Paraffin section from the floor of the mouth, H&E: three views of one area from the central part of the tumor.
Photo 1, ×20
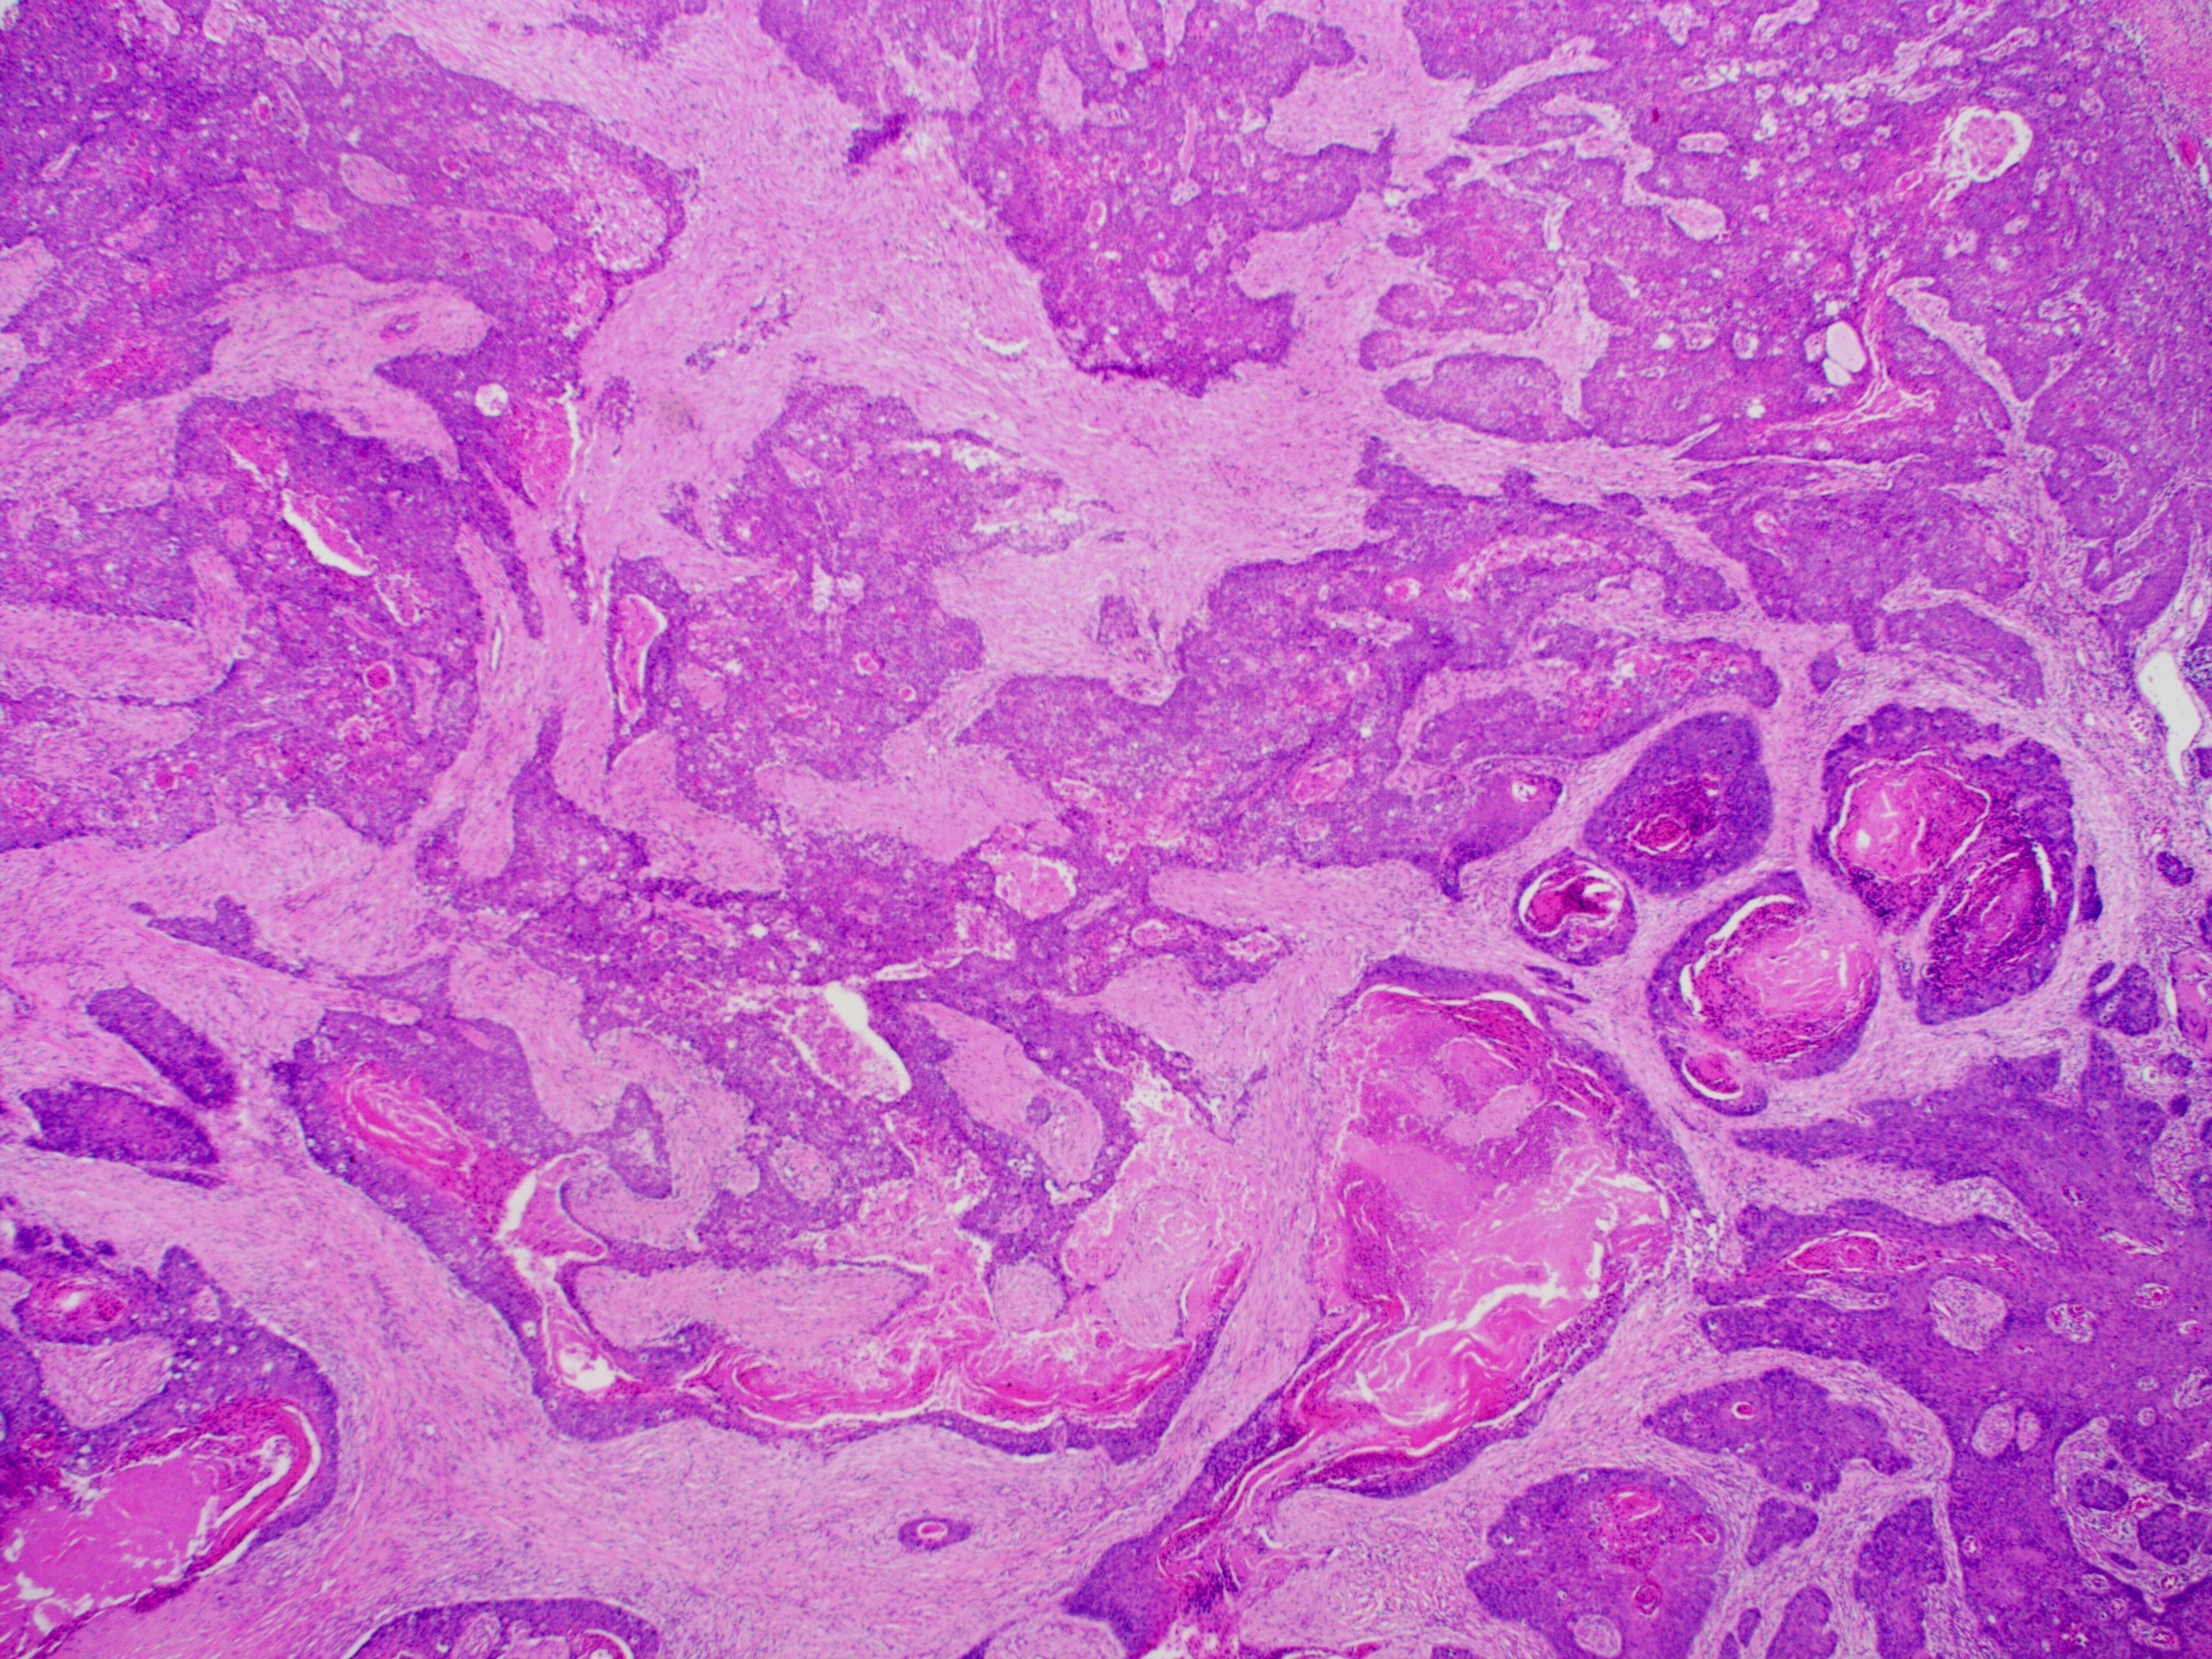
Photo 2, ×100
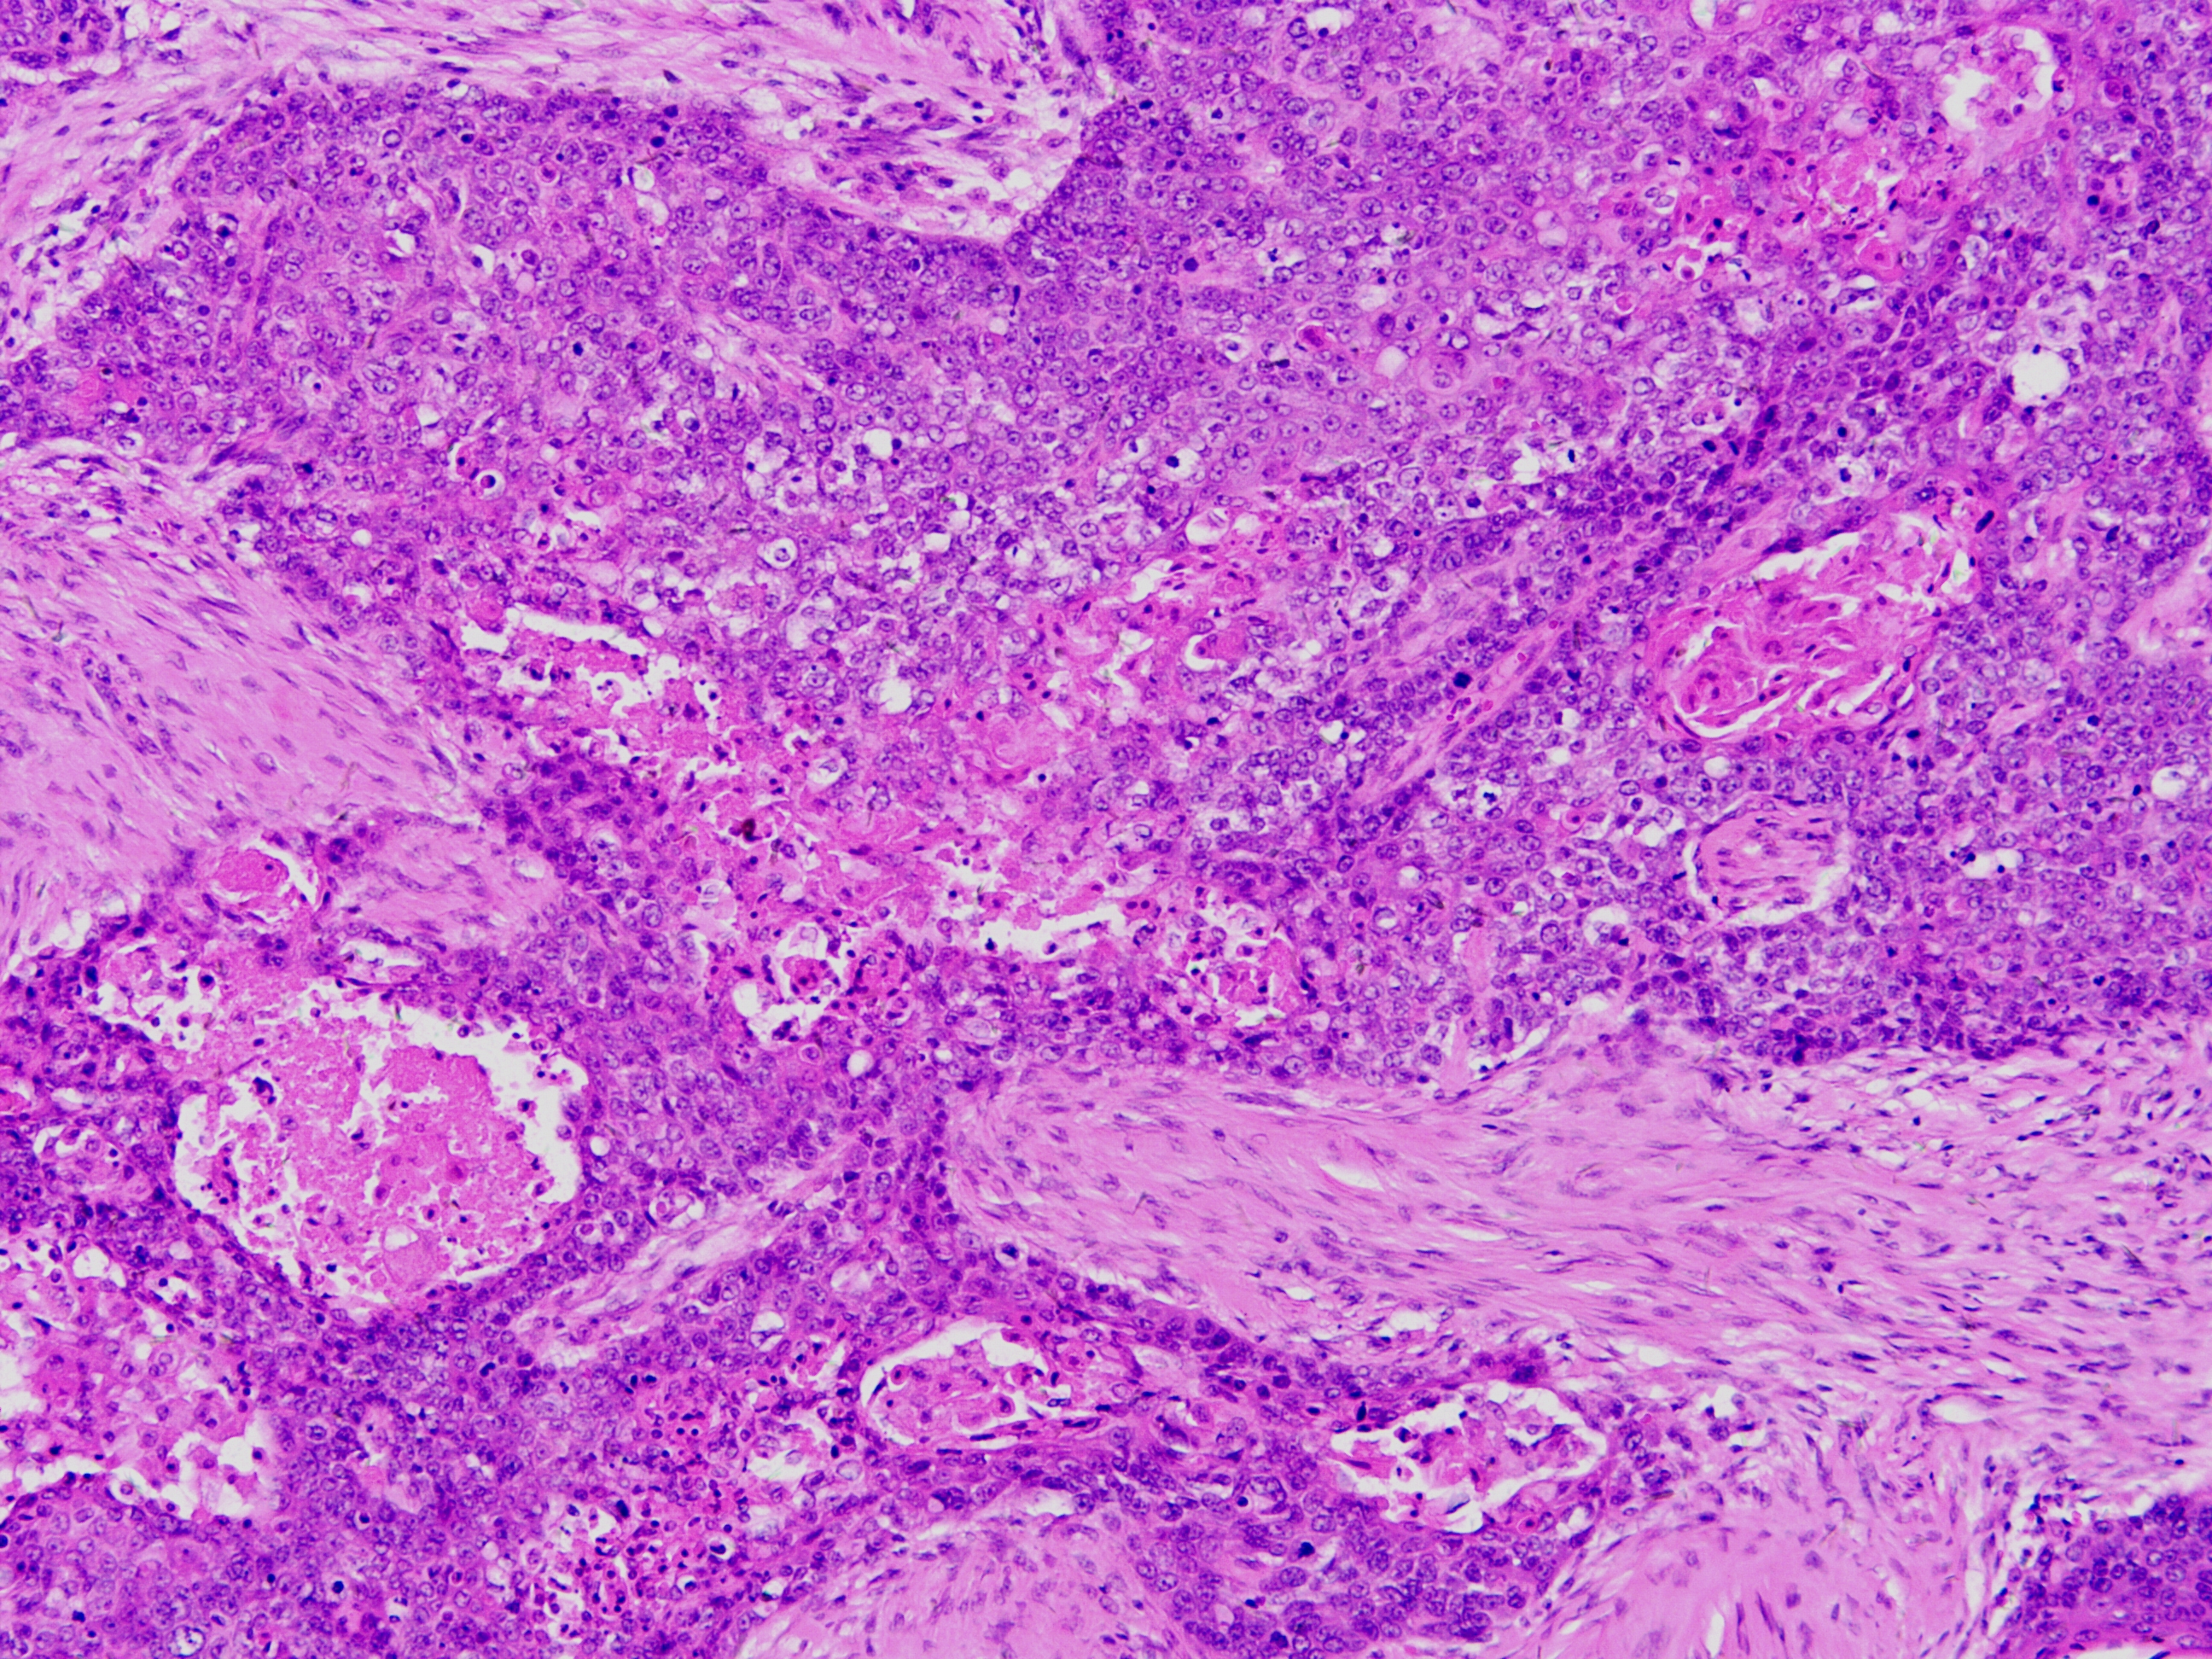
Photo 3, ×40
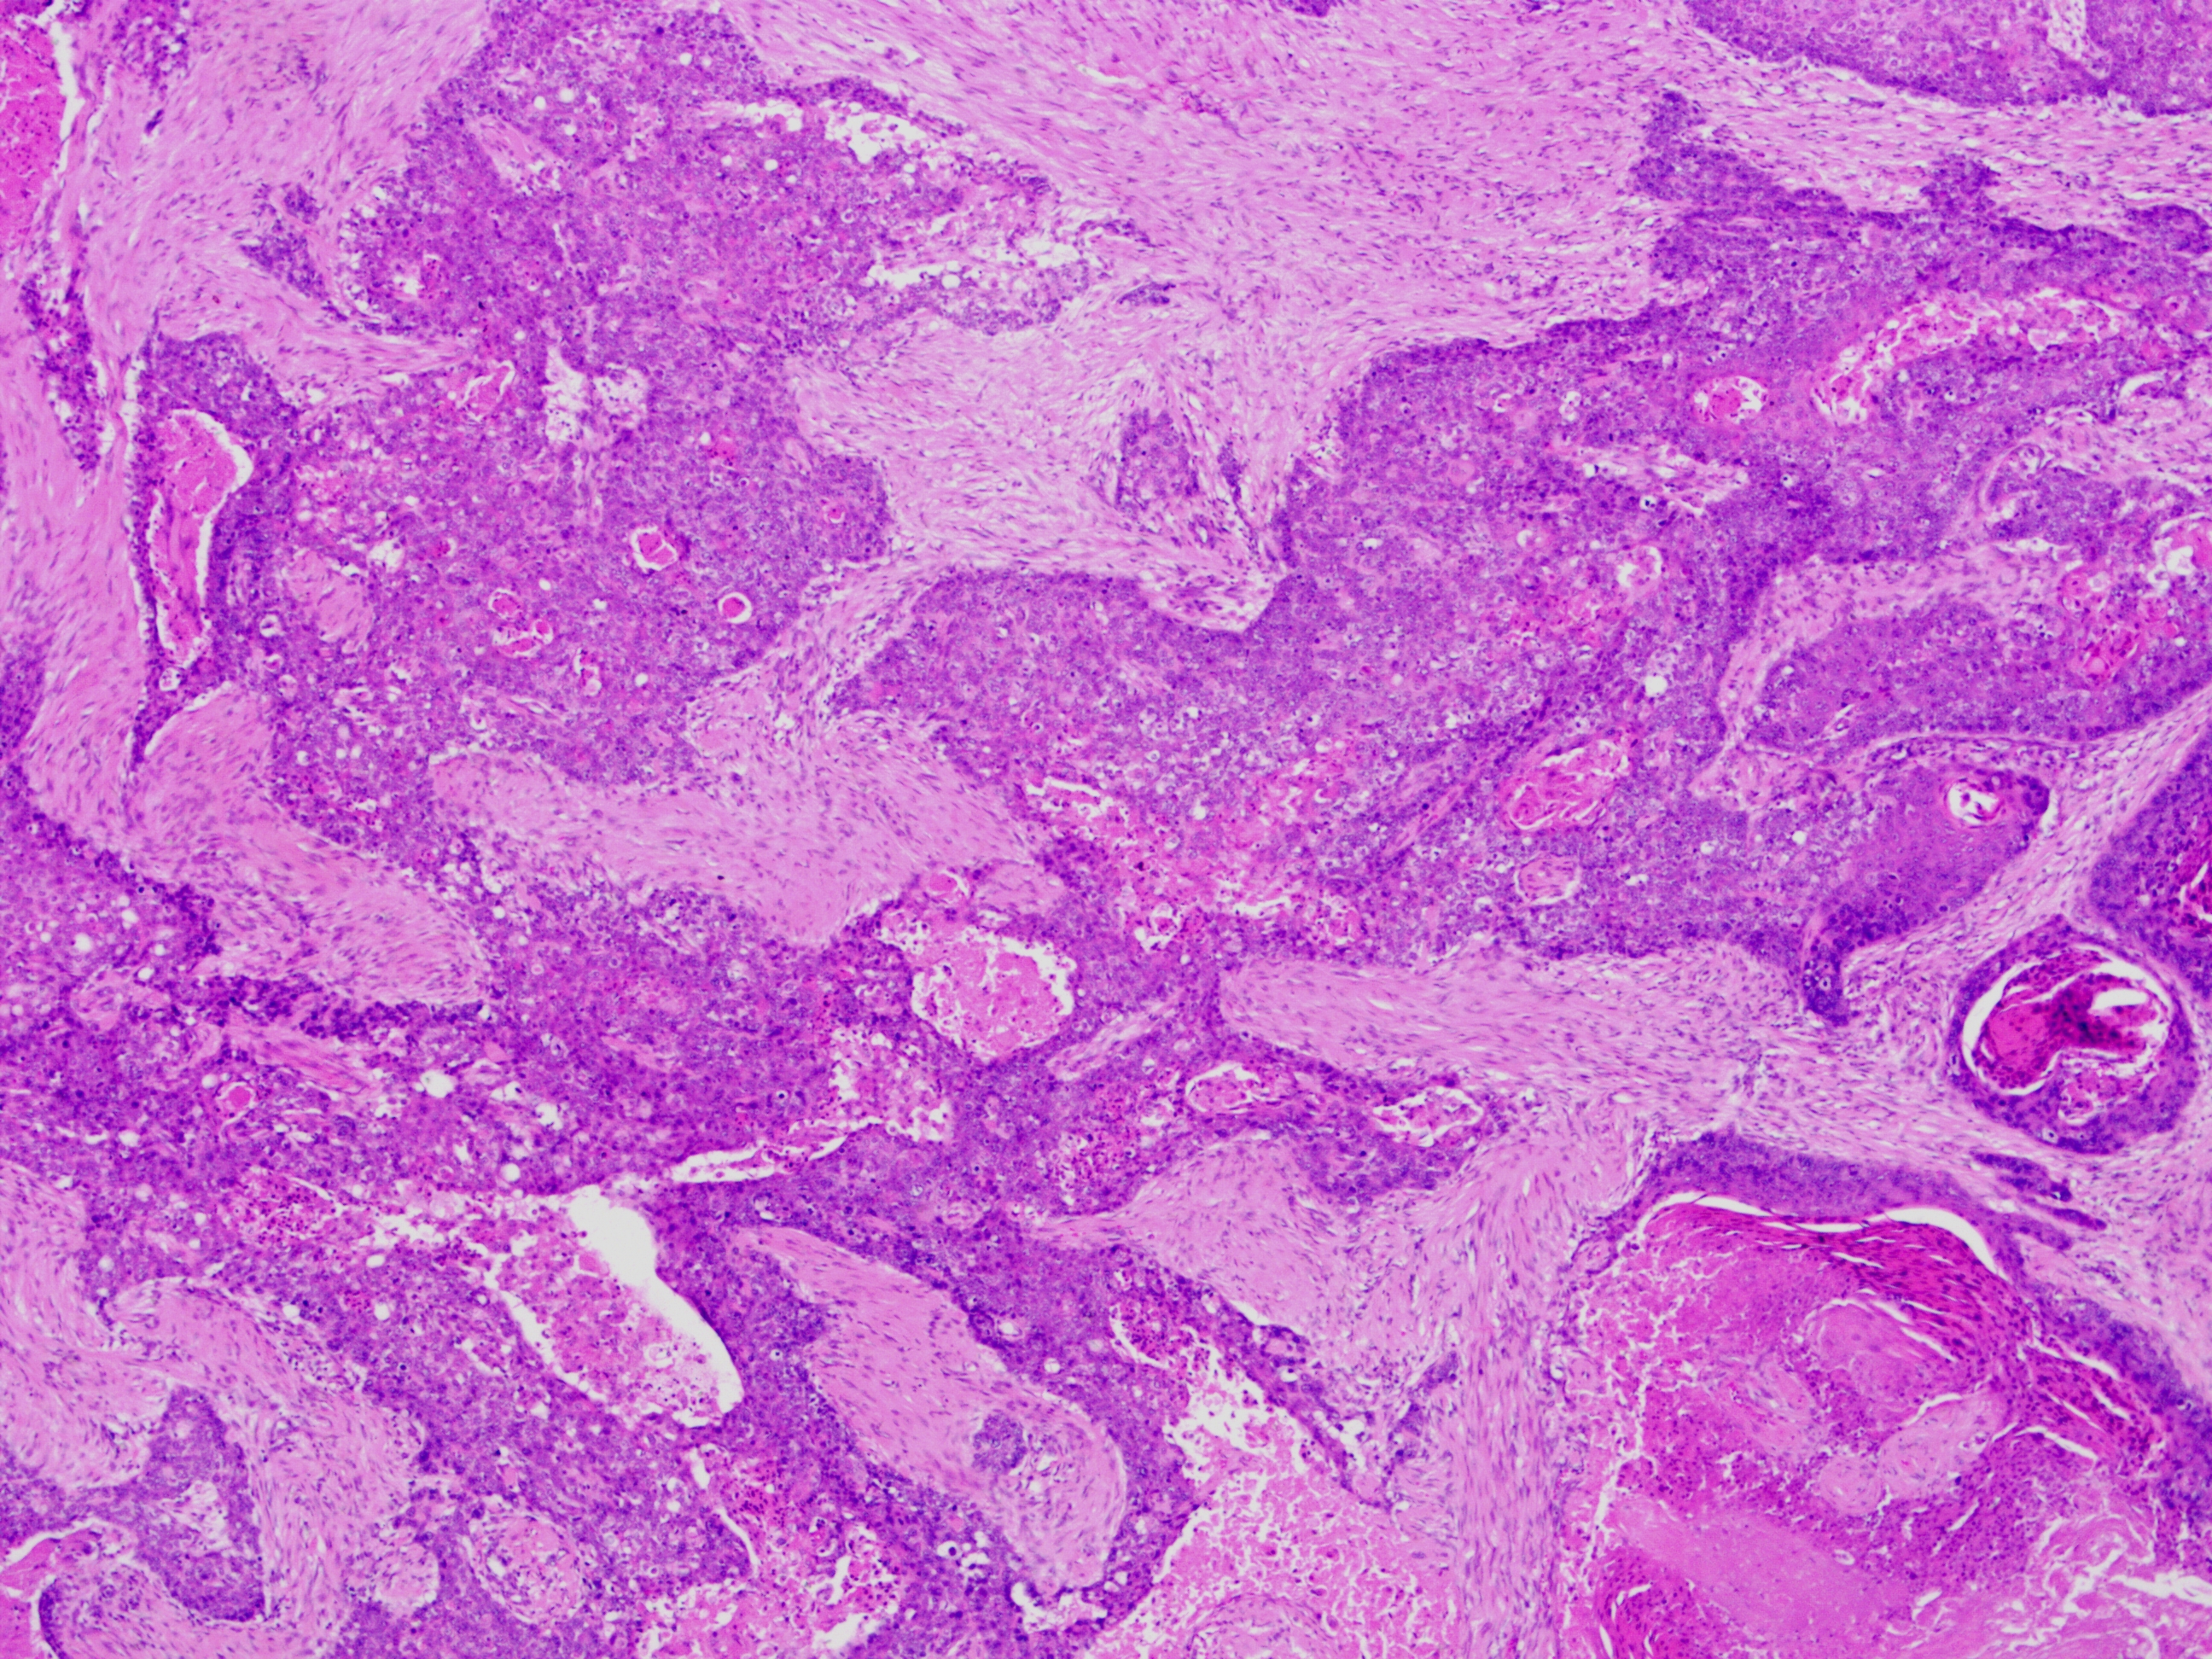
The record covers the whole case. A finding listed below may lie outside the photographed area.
The recorded diagnosis is squamous cell carcinoma, moderately differentiated. The record notes vascular invasion and regional lymph node metastasis. There is no record of perineural invasion. The surgical margin was recorded as negative.